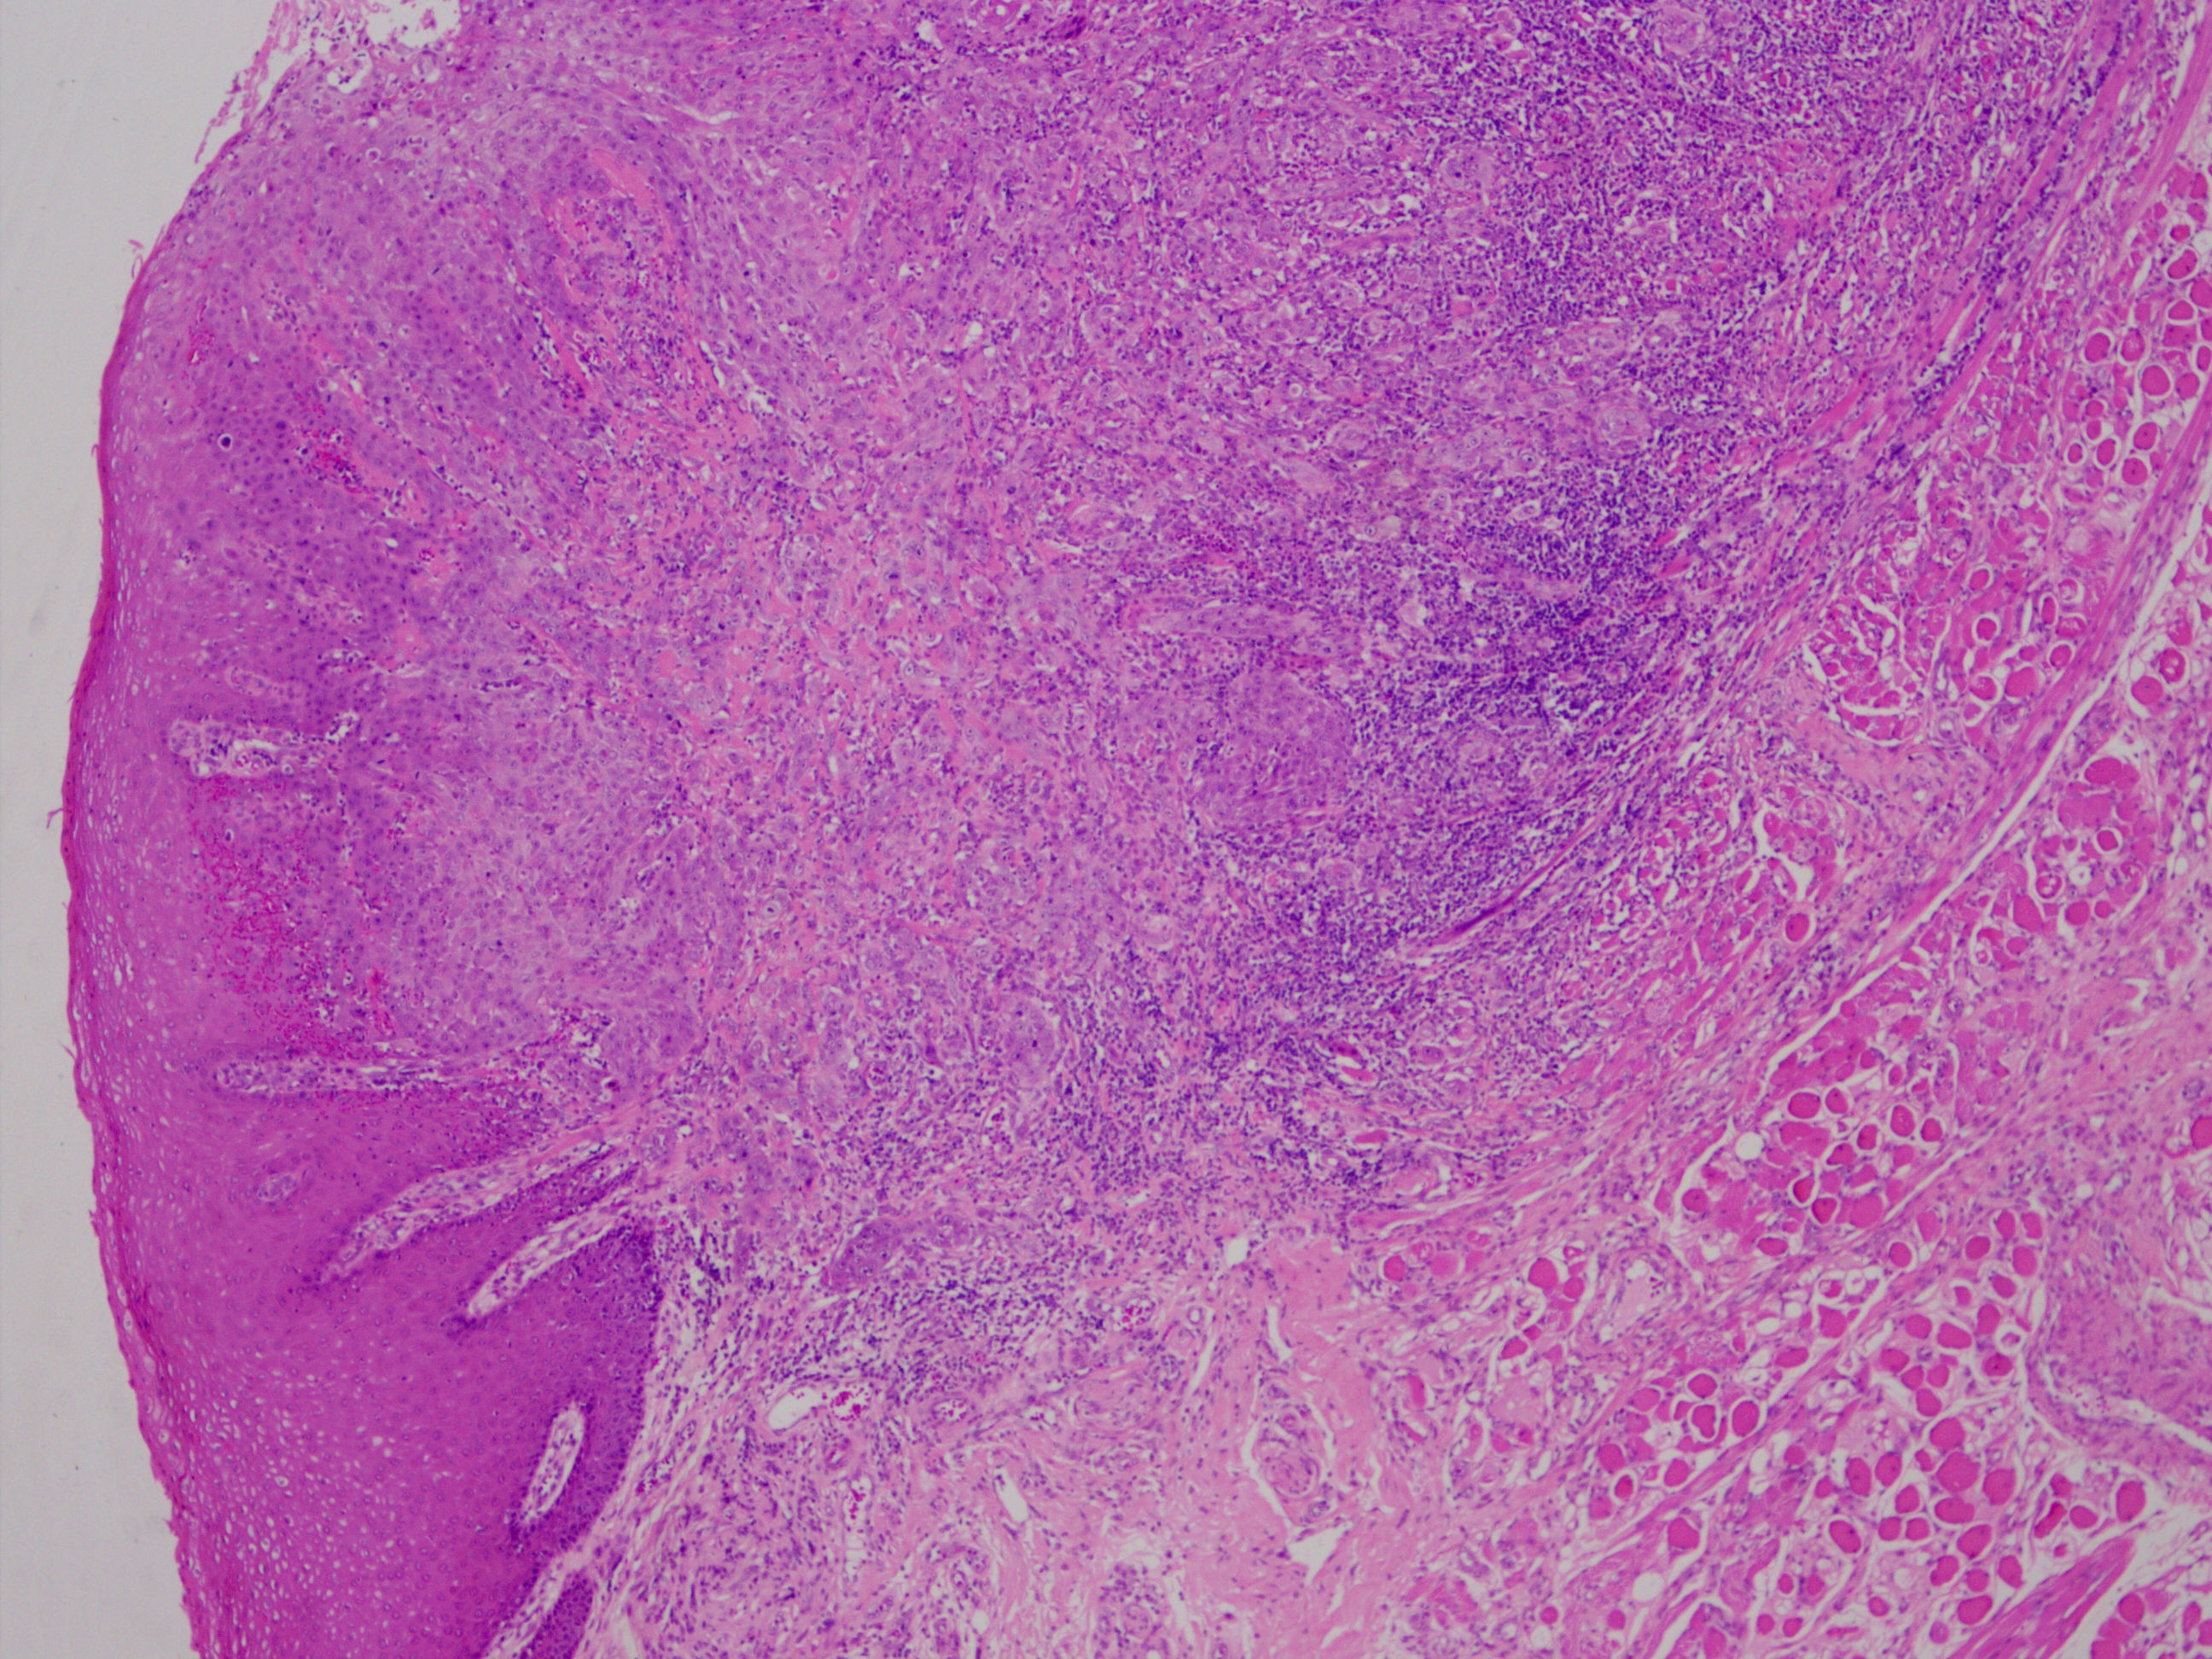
View 1: 4x objective.
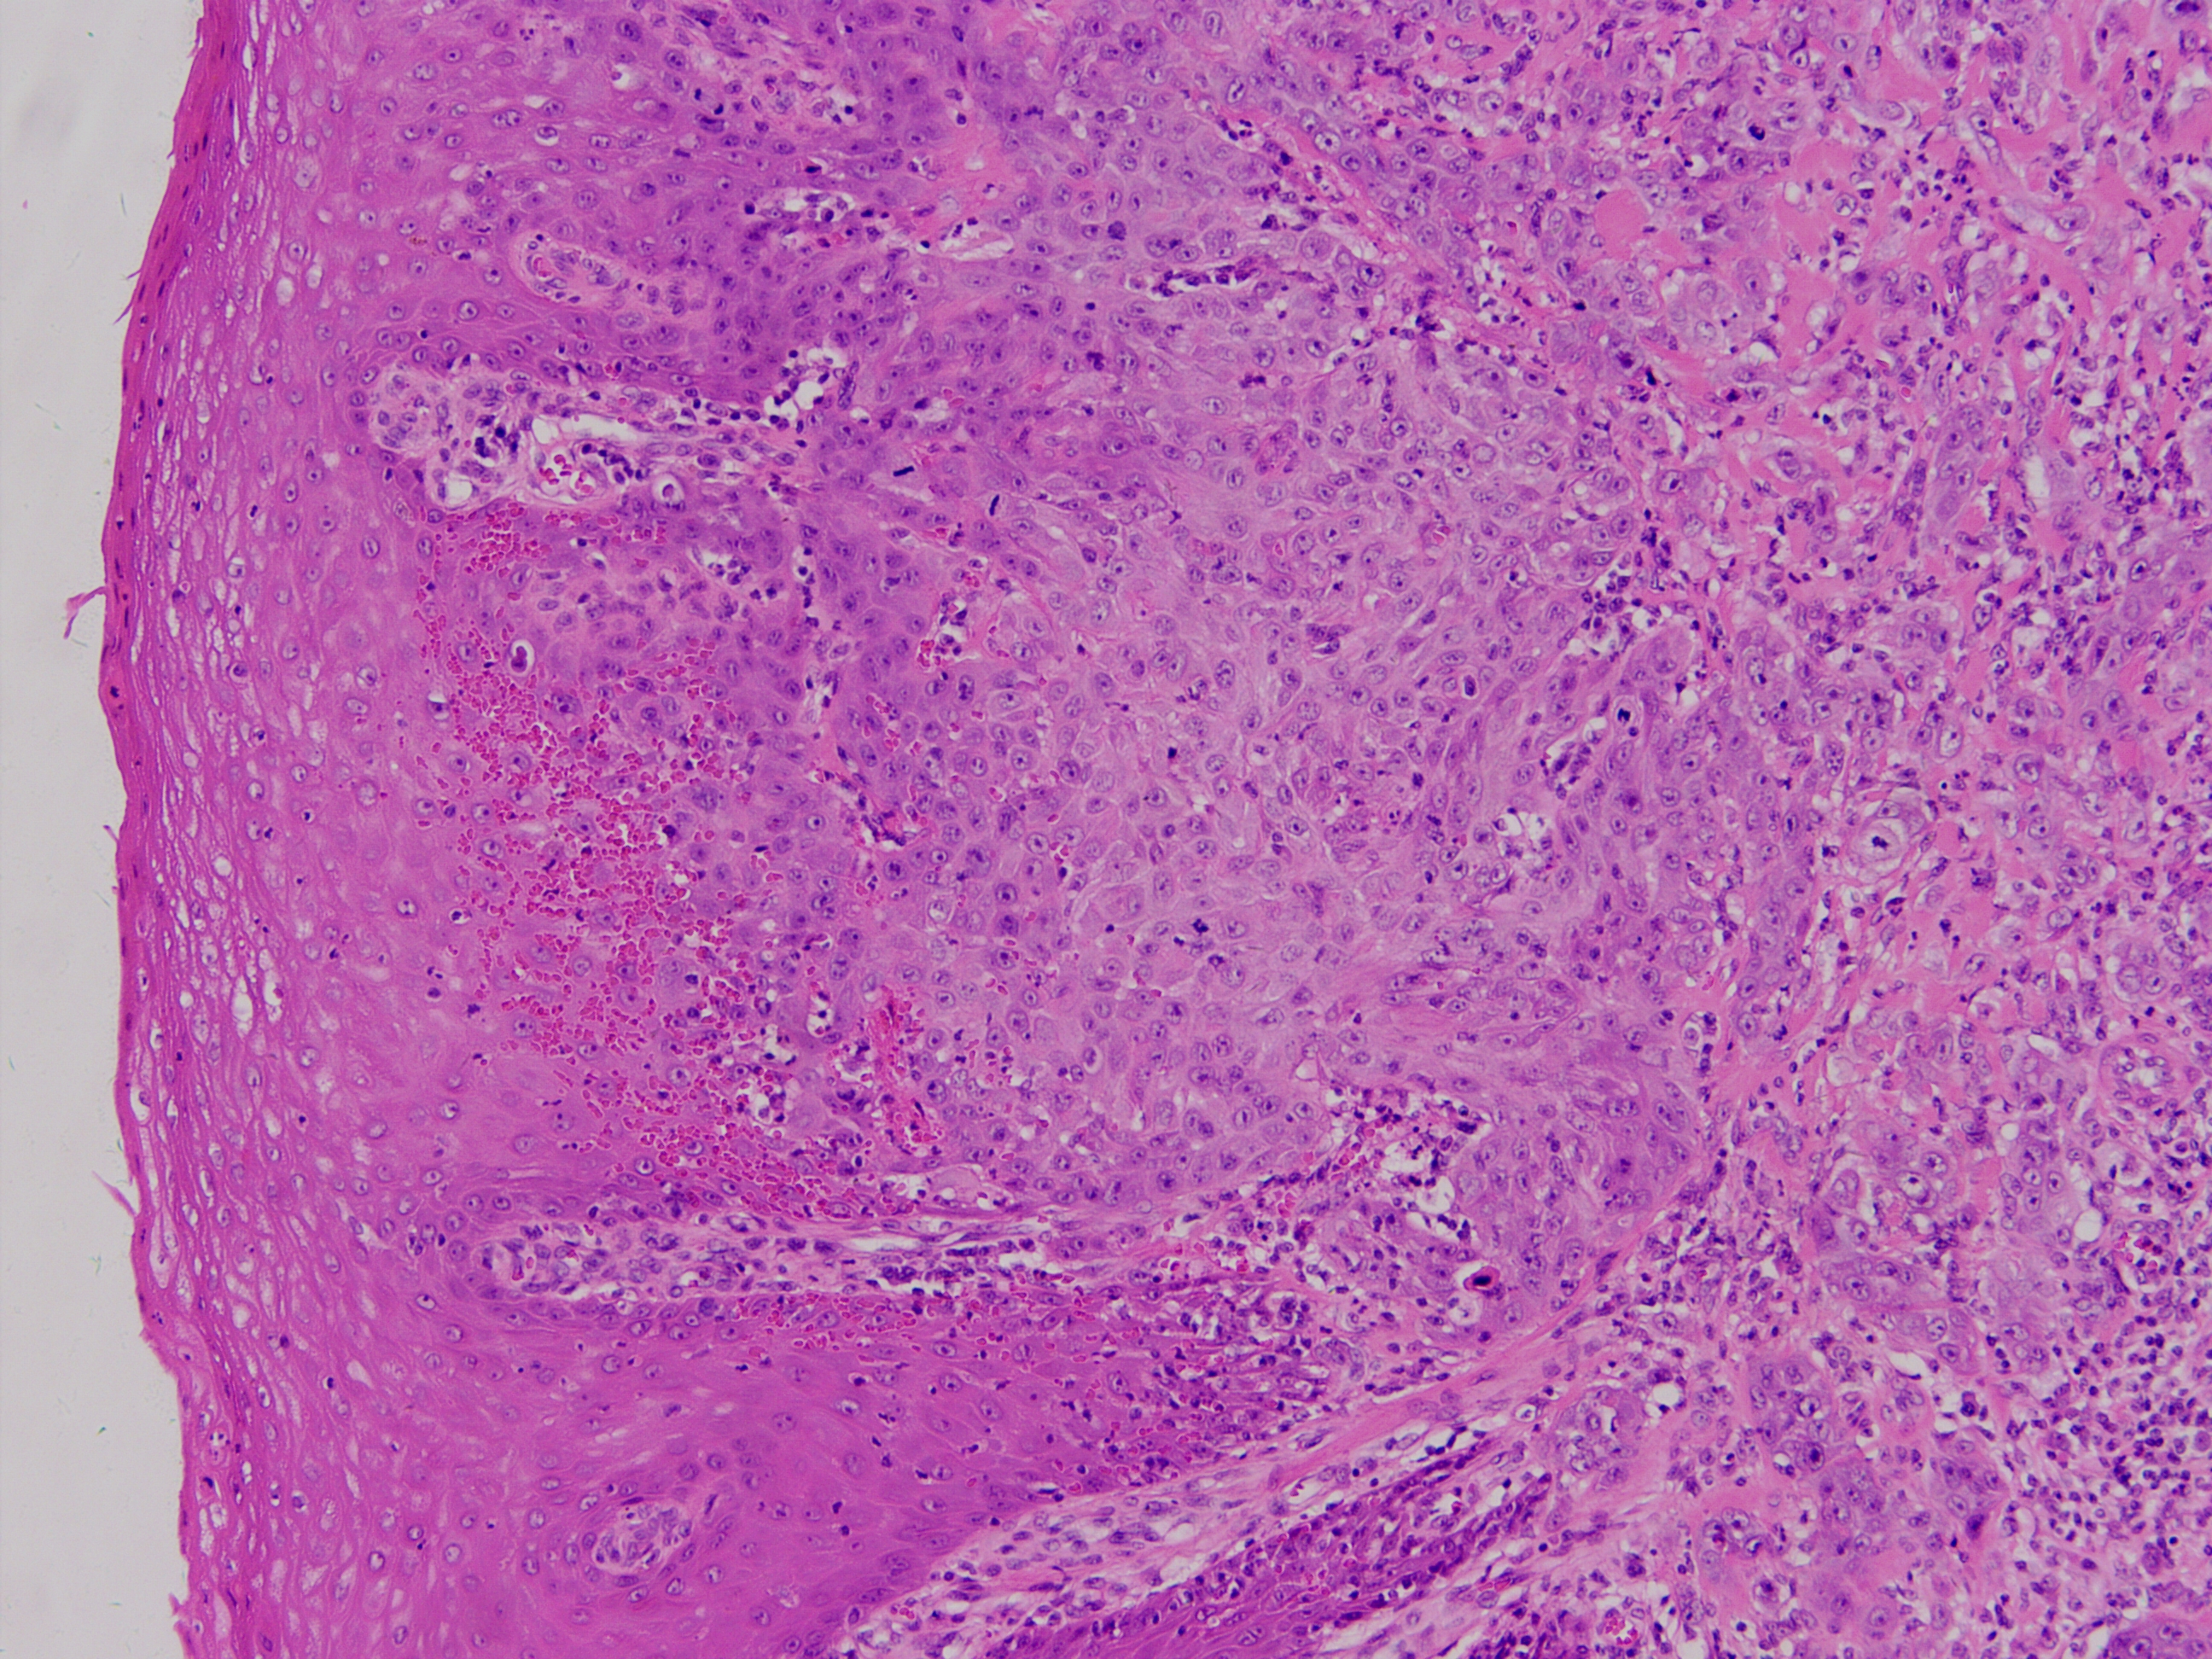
View 2: 10x objective.
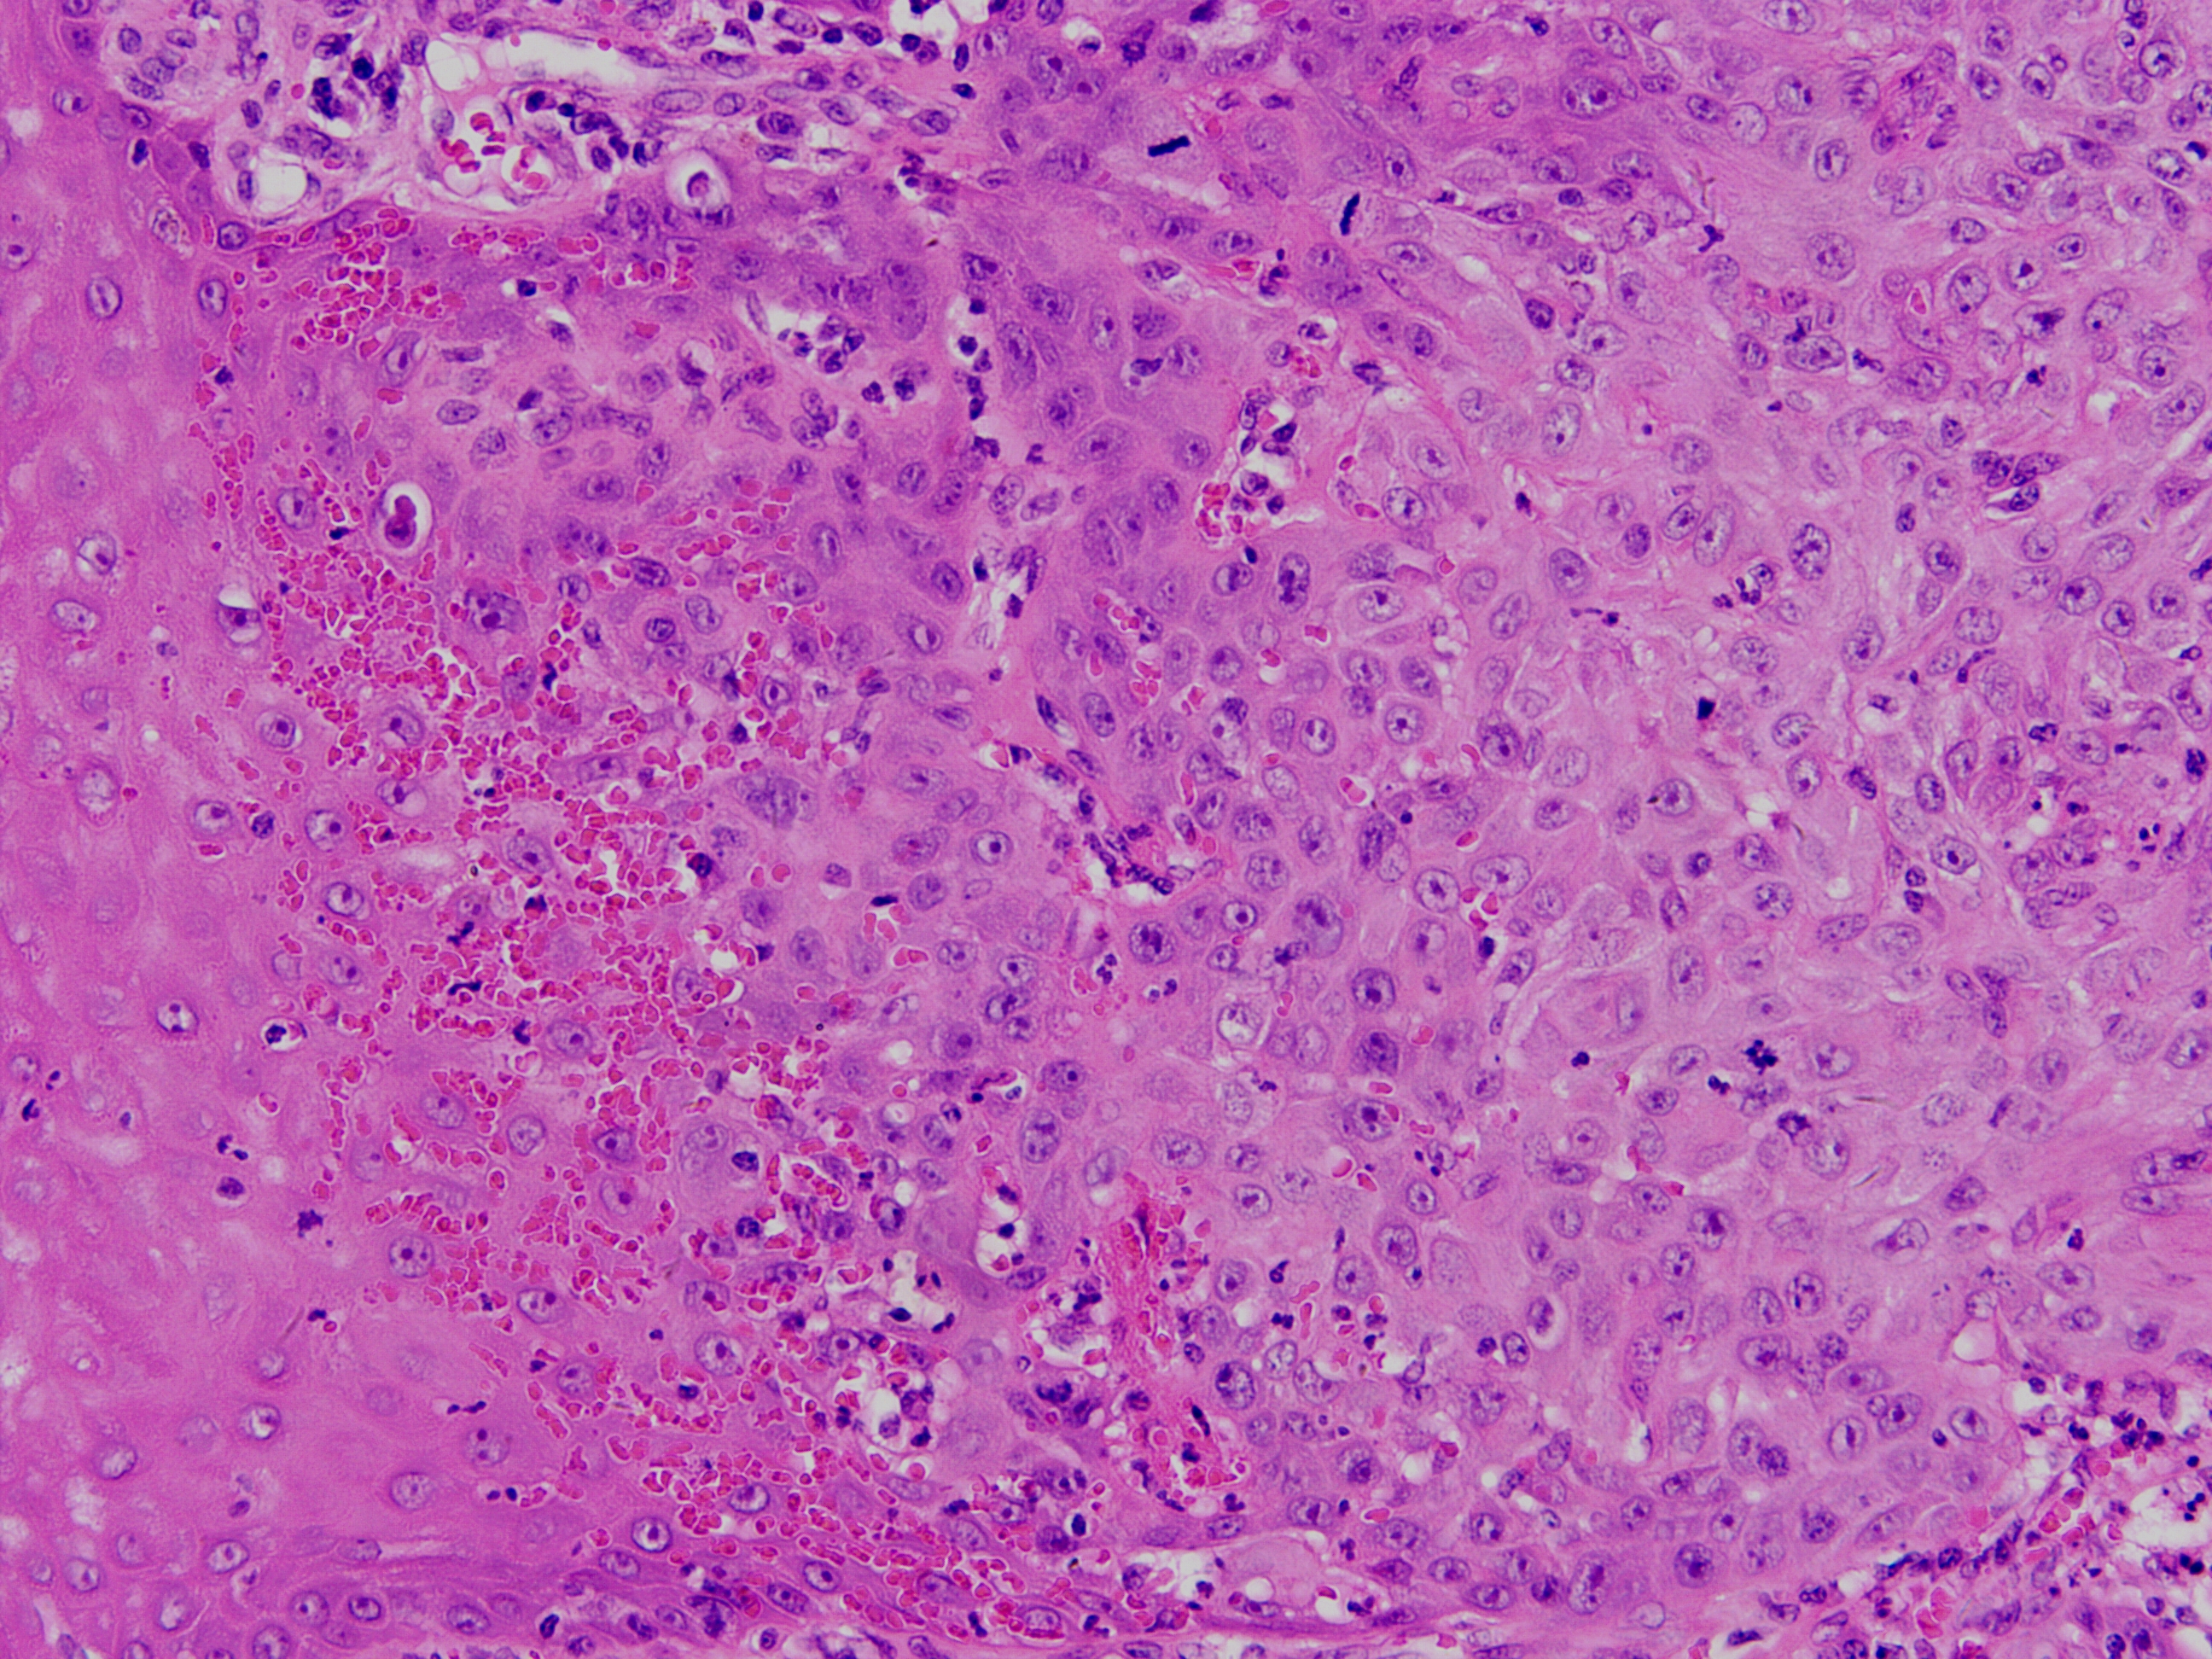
View 3: 20x objective.
Formalin-fixed, paraffin-embedded tissue from the tongue, stained with H&E; three microscope photos from the tumor.
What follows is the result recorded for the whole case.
The recorded diagnosis is squamous cell carcinoma (SCC), moderately differentiated.